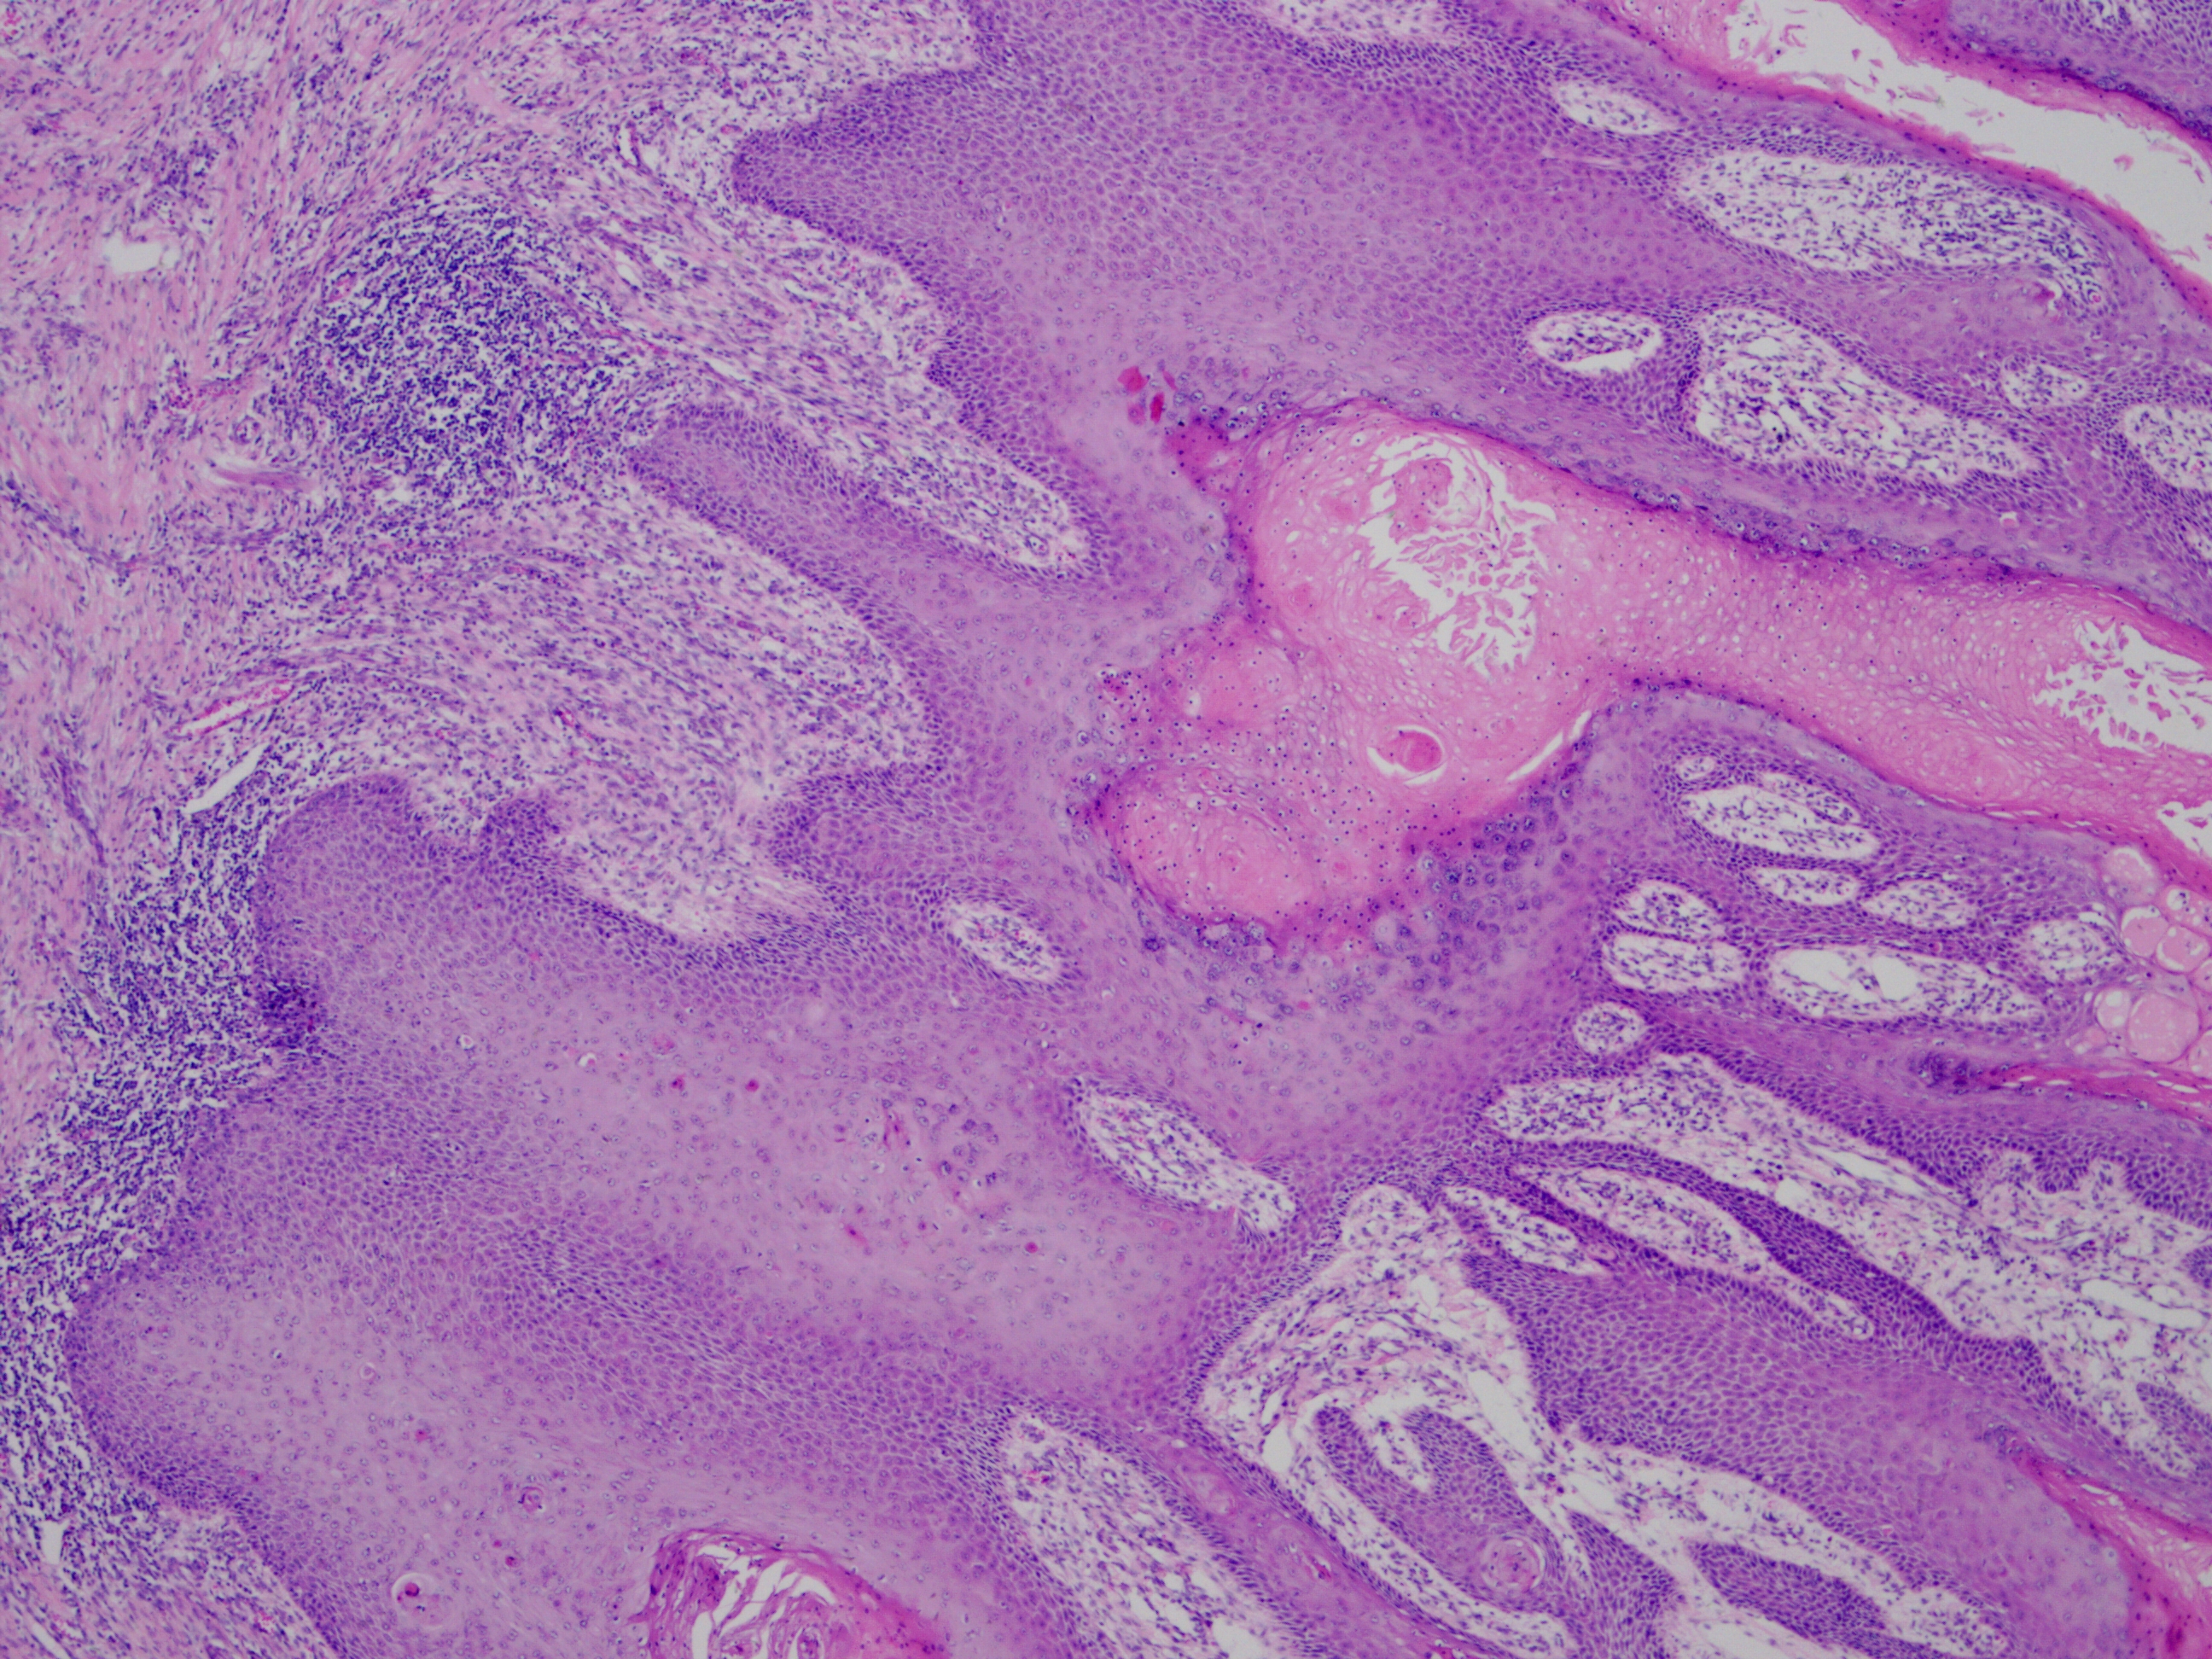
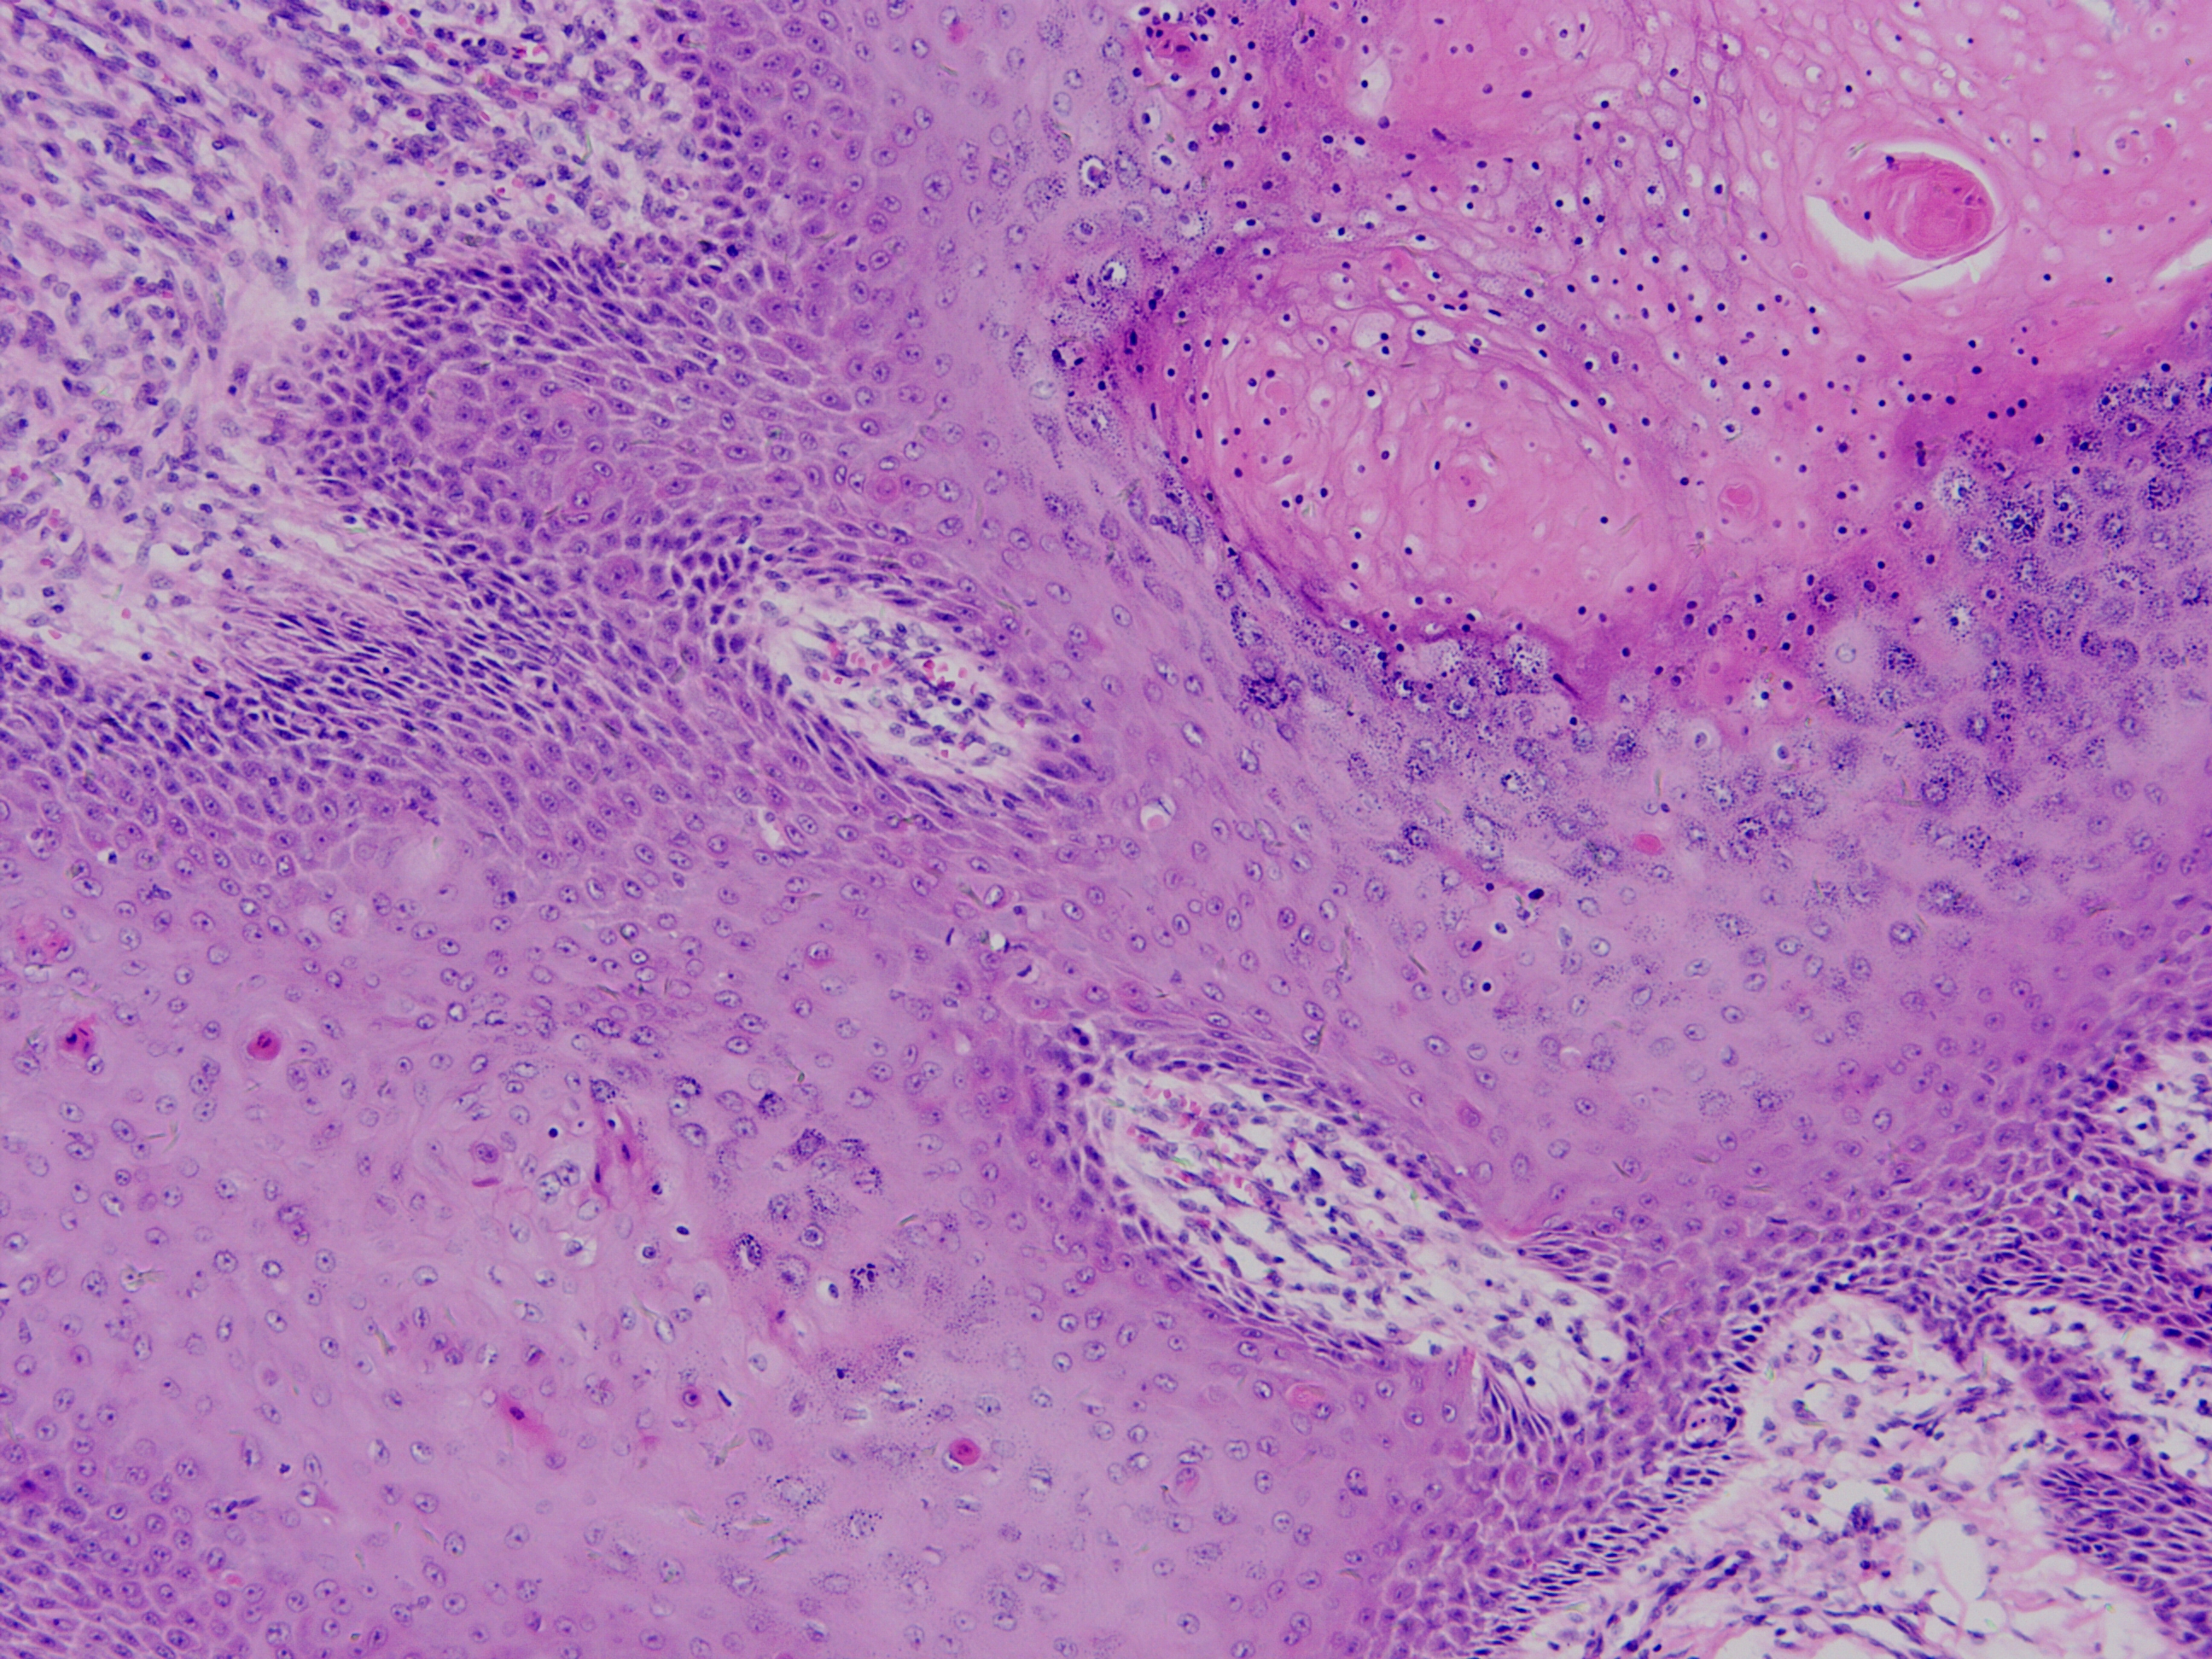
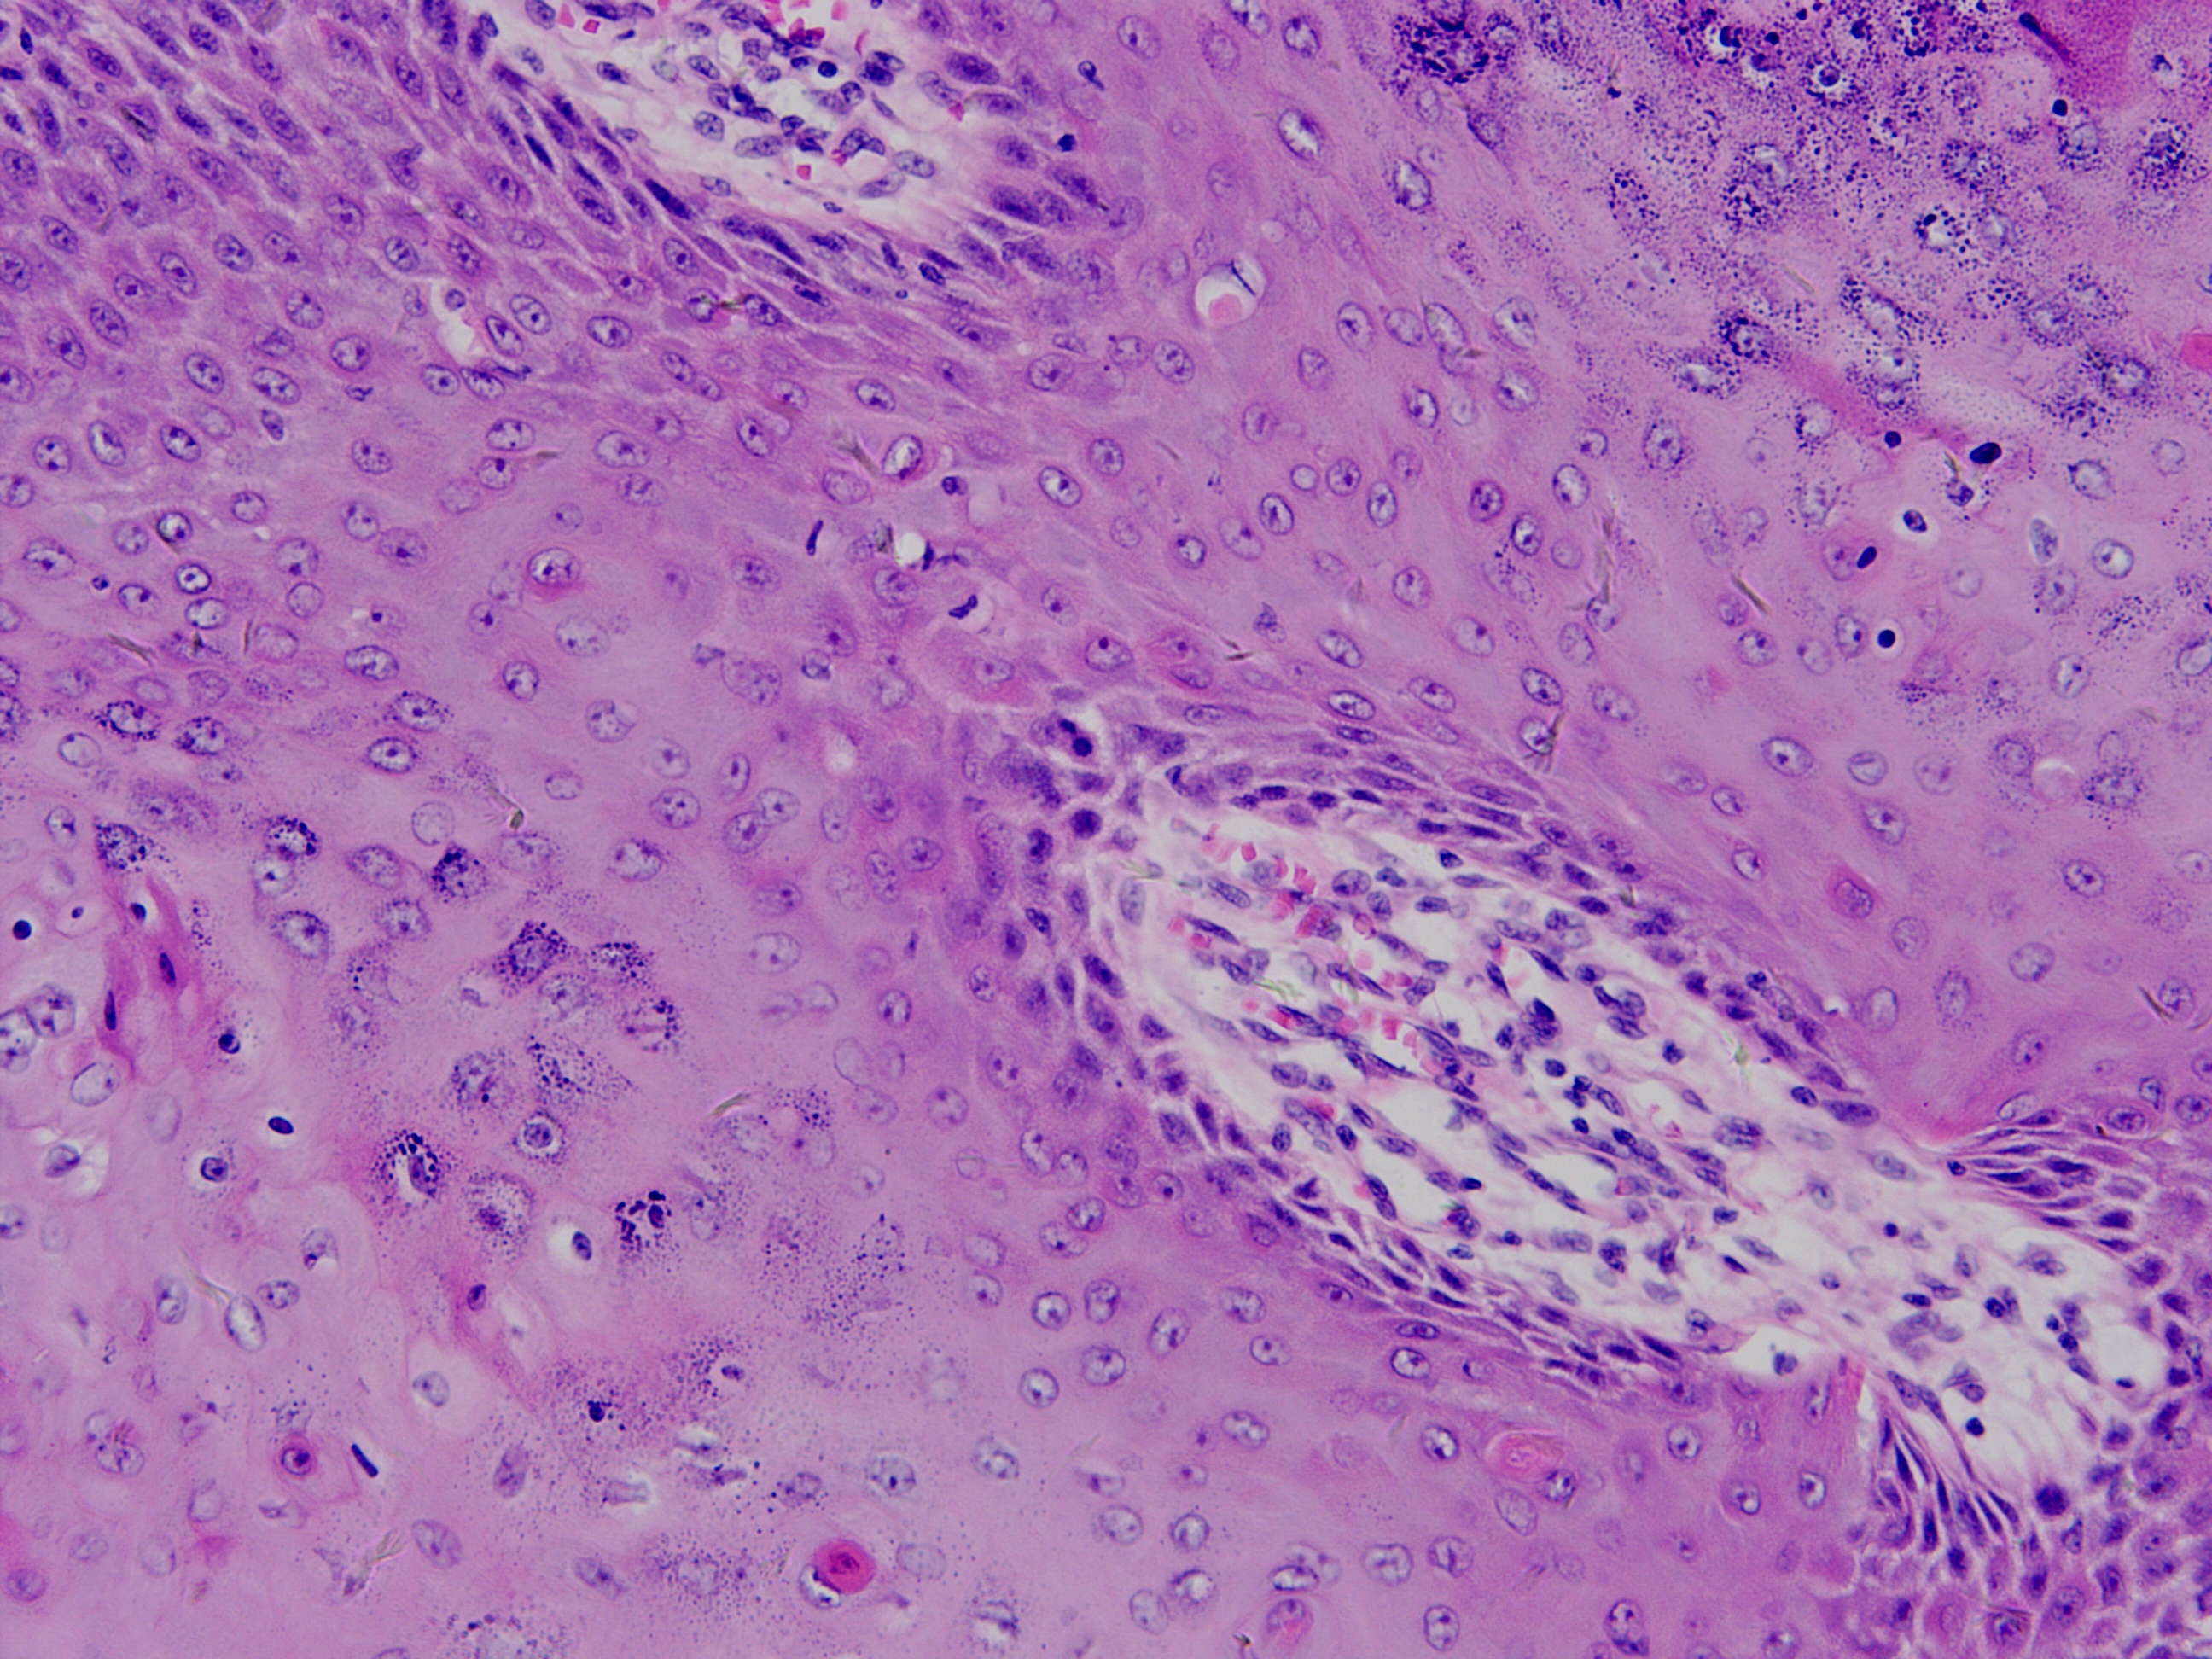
Formalin-fixed, paraffin-embedded tissue from the tongue, stained with H&E; three microscope photos from the tumor core with objectives of 4×, 10× and 20×, in that order.
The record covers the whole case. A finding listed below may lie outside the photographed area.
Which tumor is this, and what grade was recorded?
Well differentiated squamous cell carcinoma (G1).
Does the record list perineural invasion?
No.
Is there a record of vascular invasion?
No, none was recorded.
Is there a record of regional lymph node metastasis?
No.
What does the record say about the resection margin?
Negative.